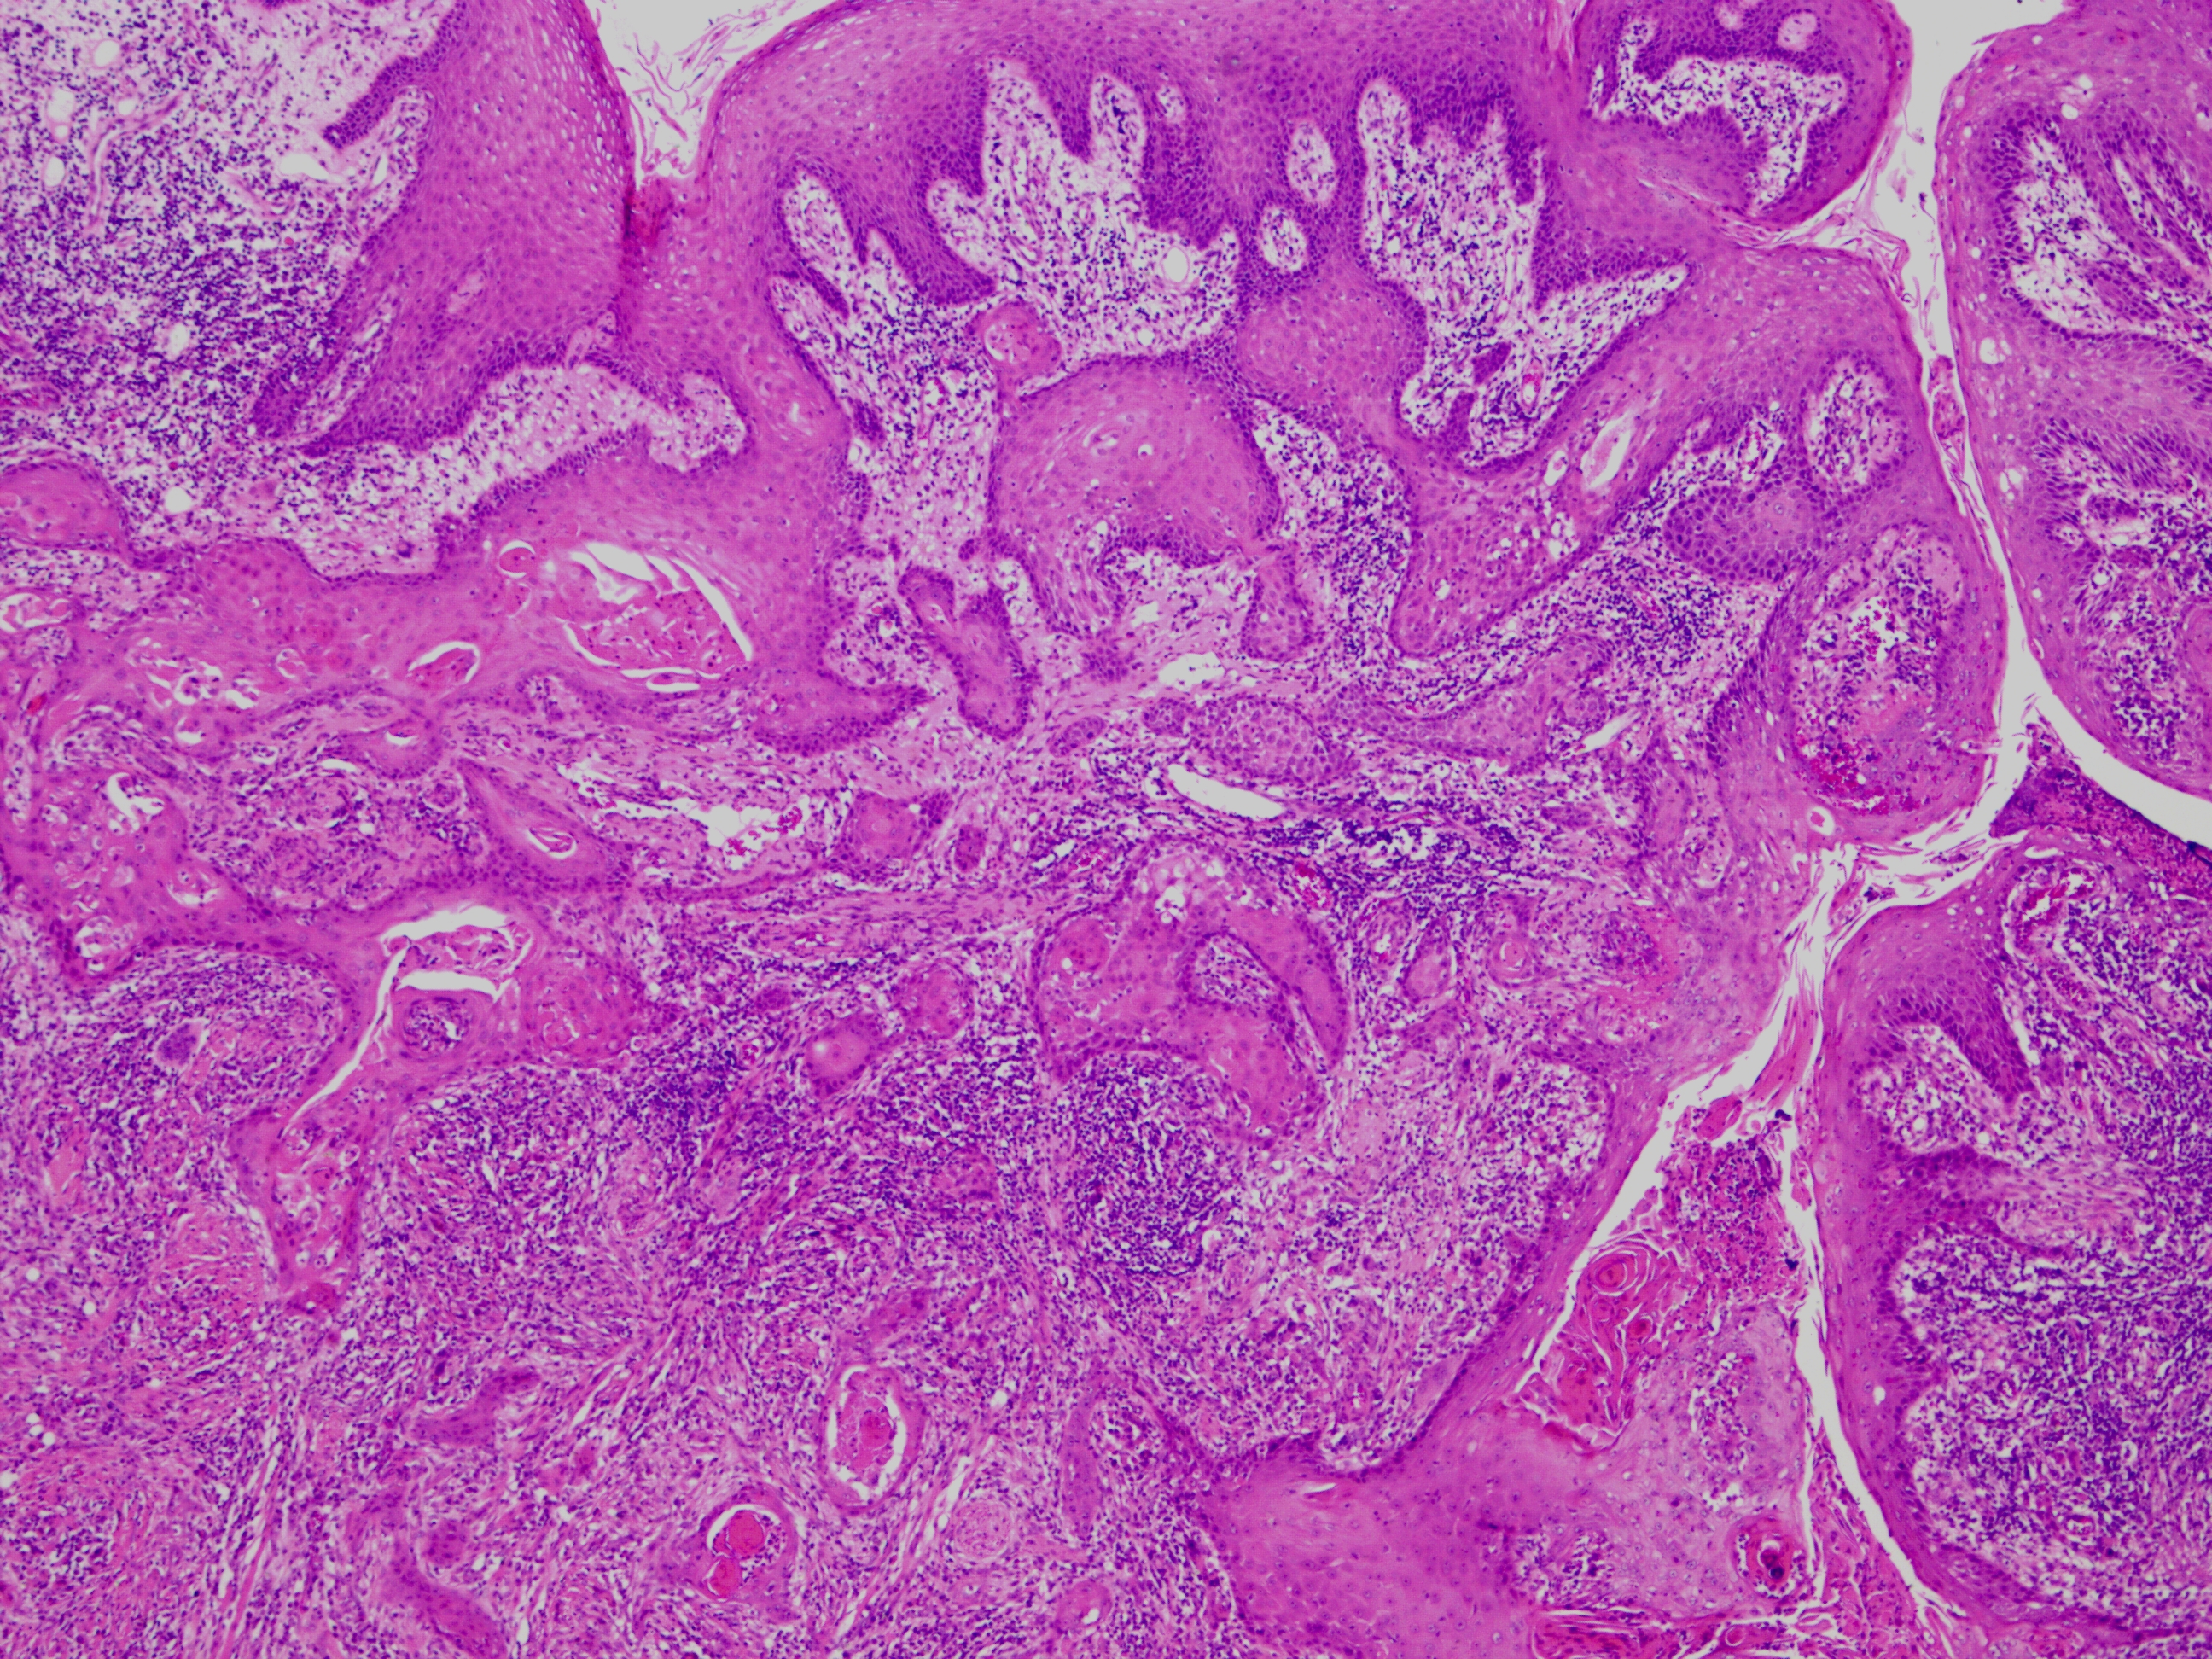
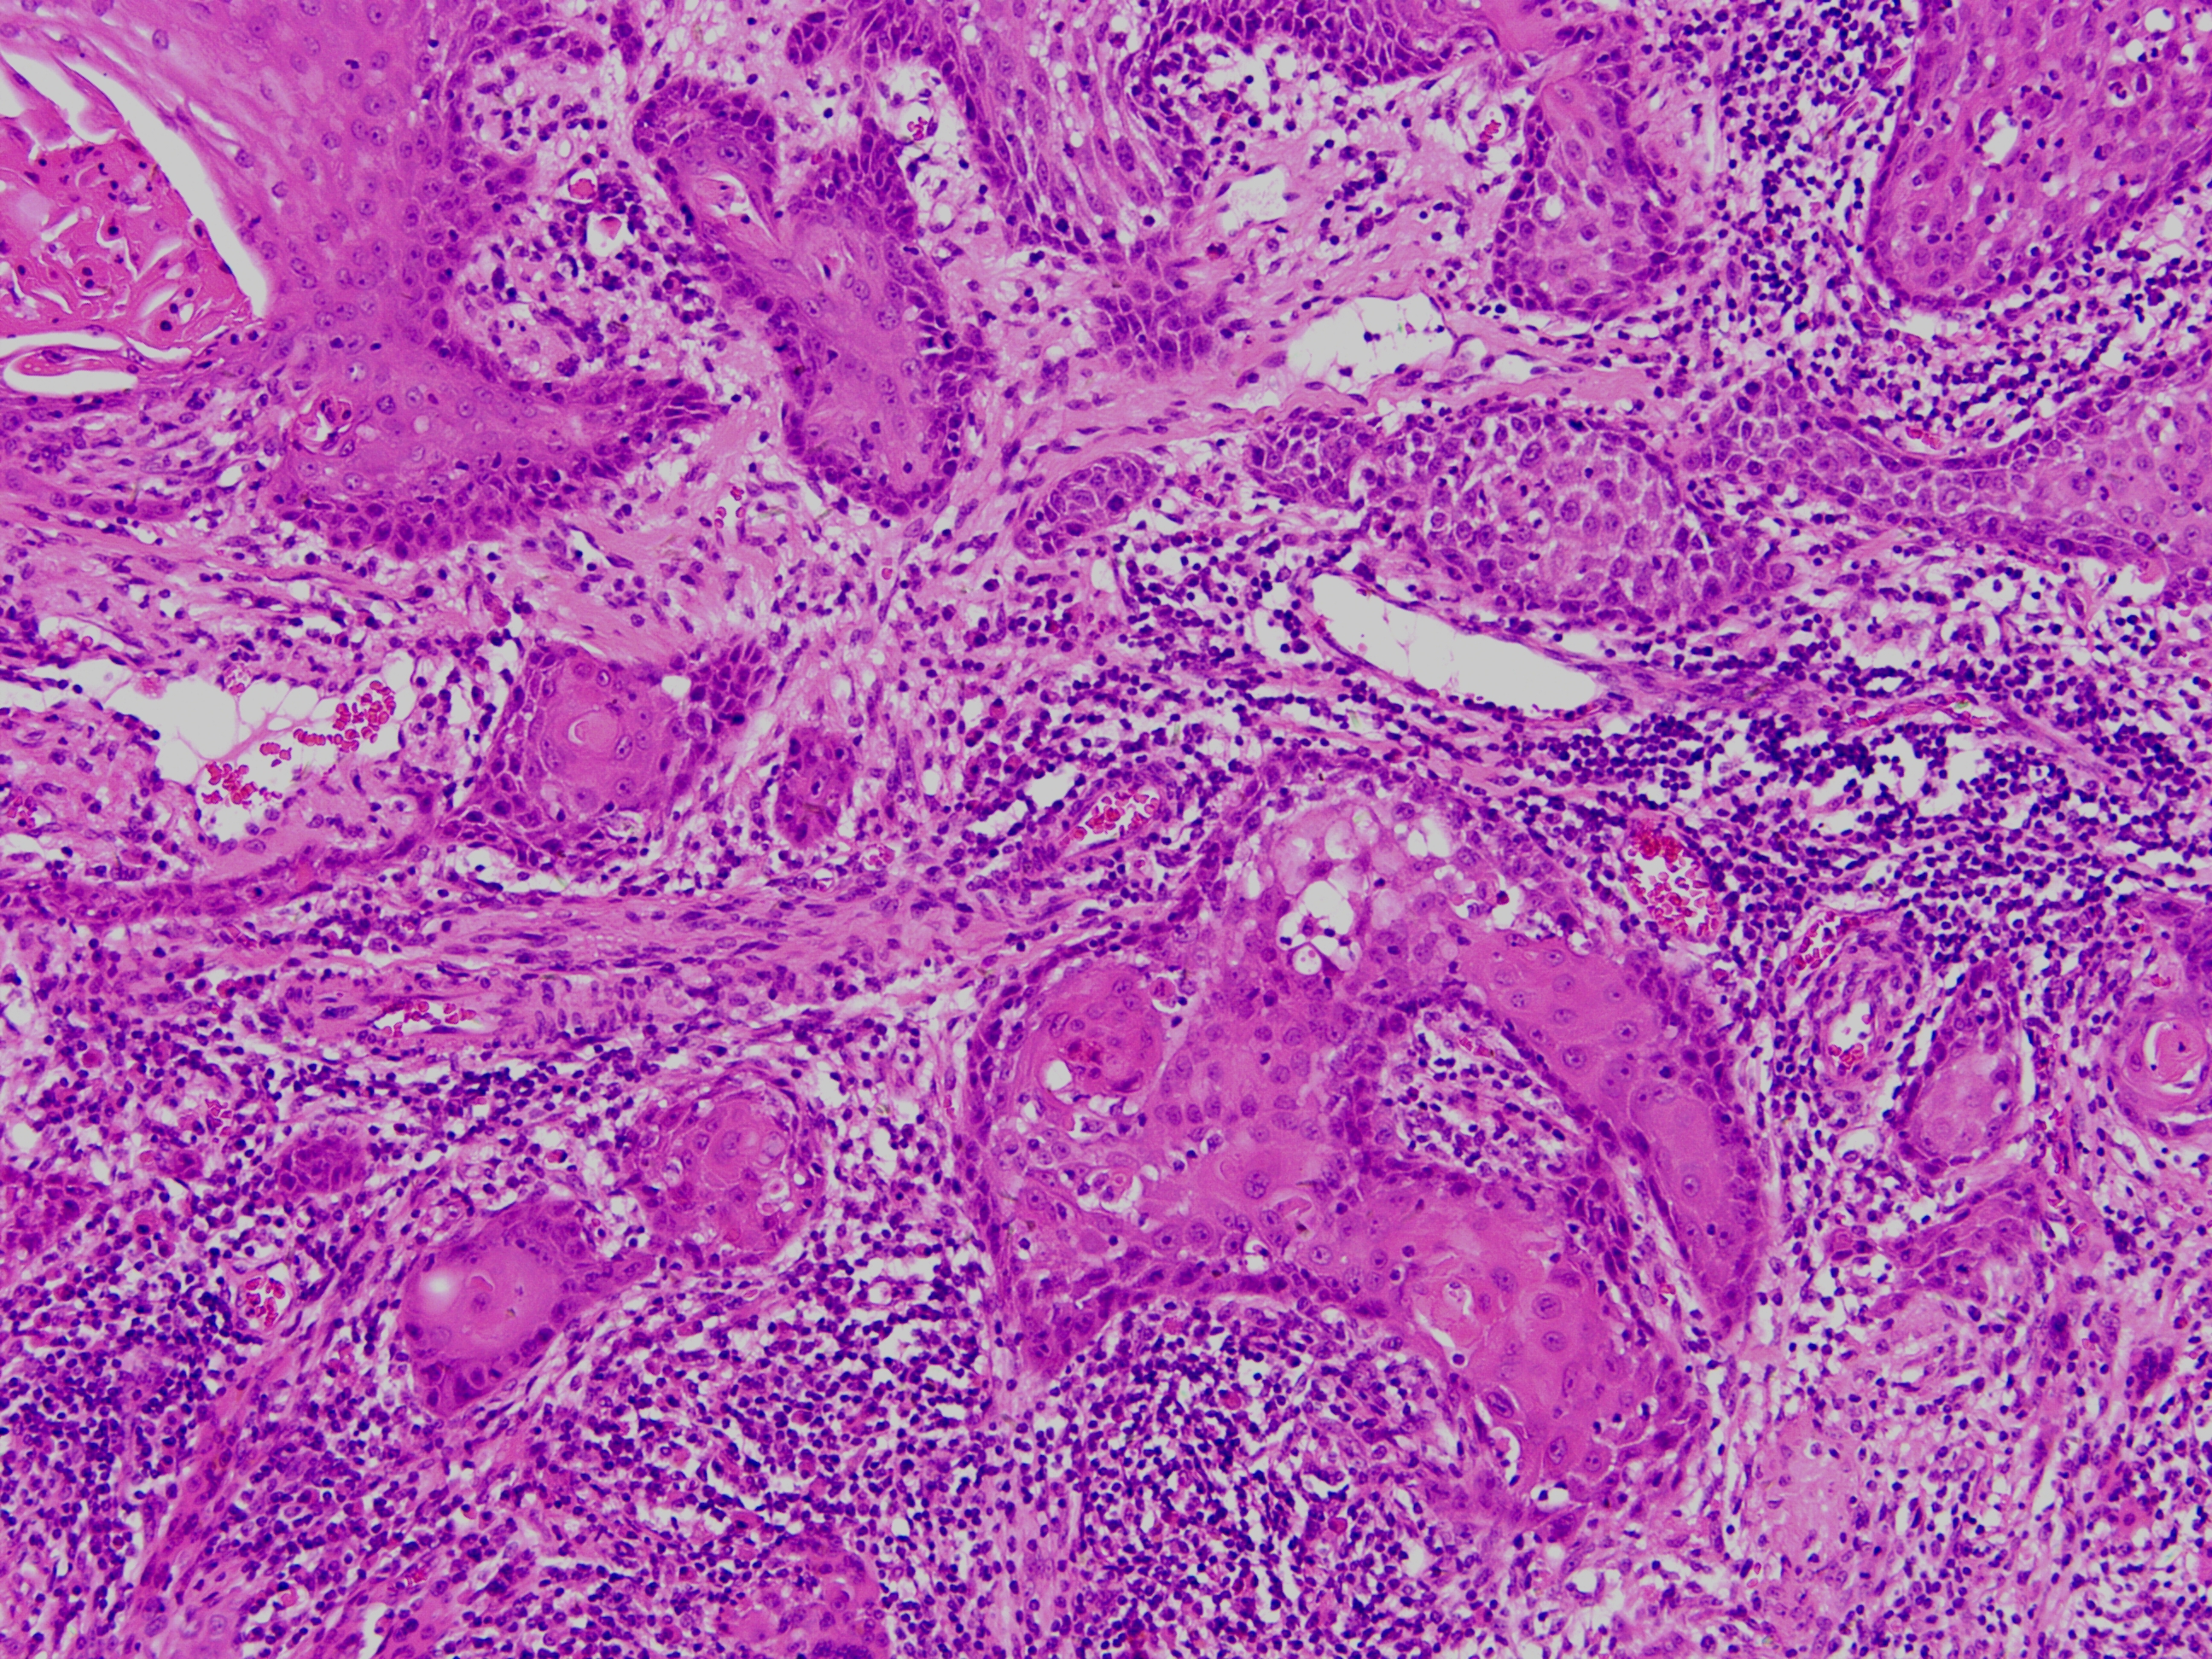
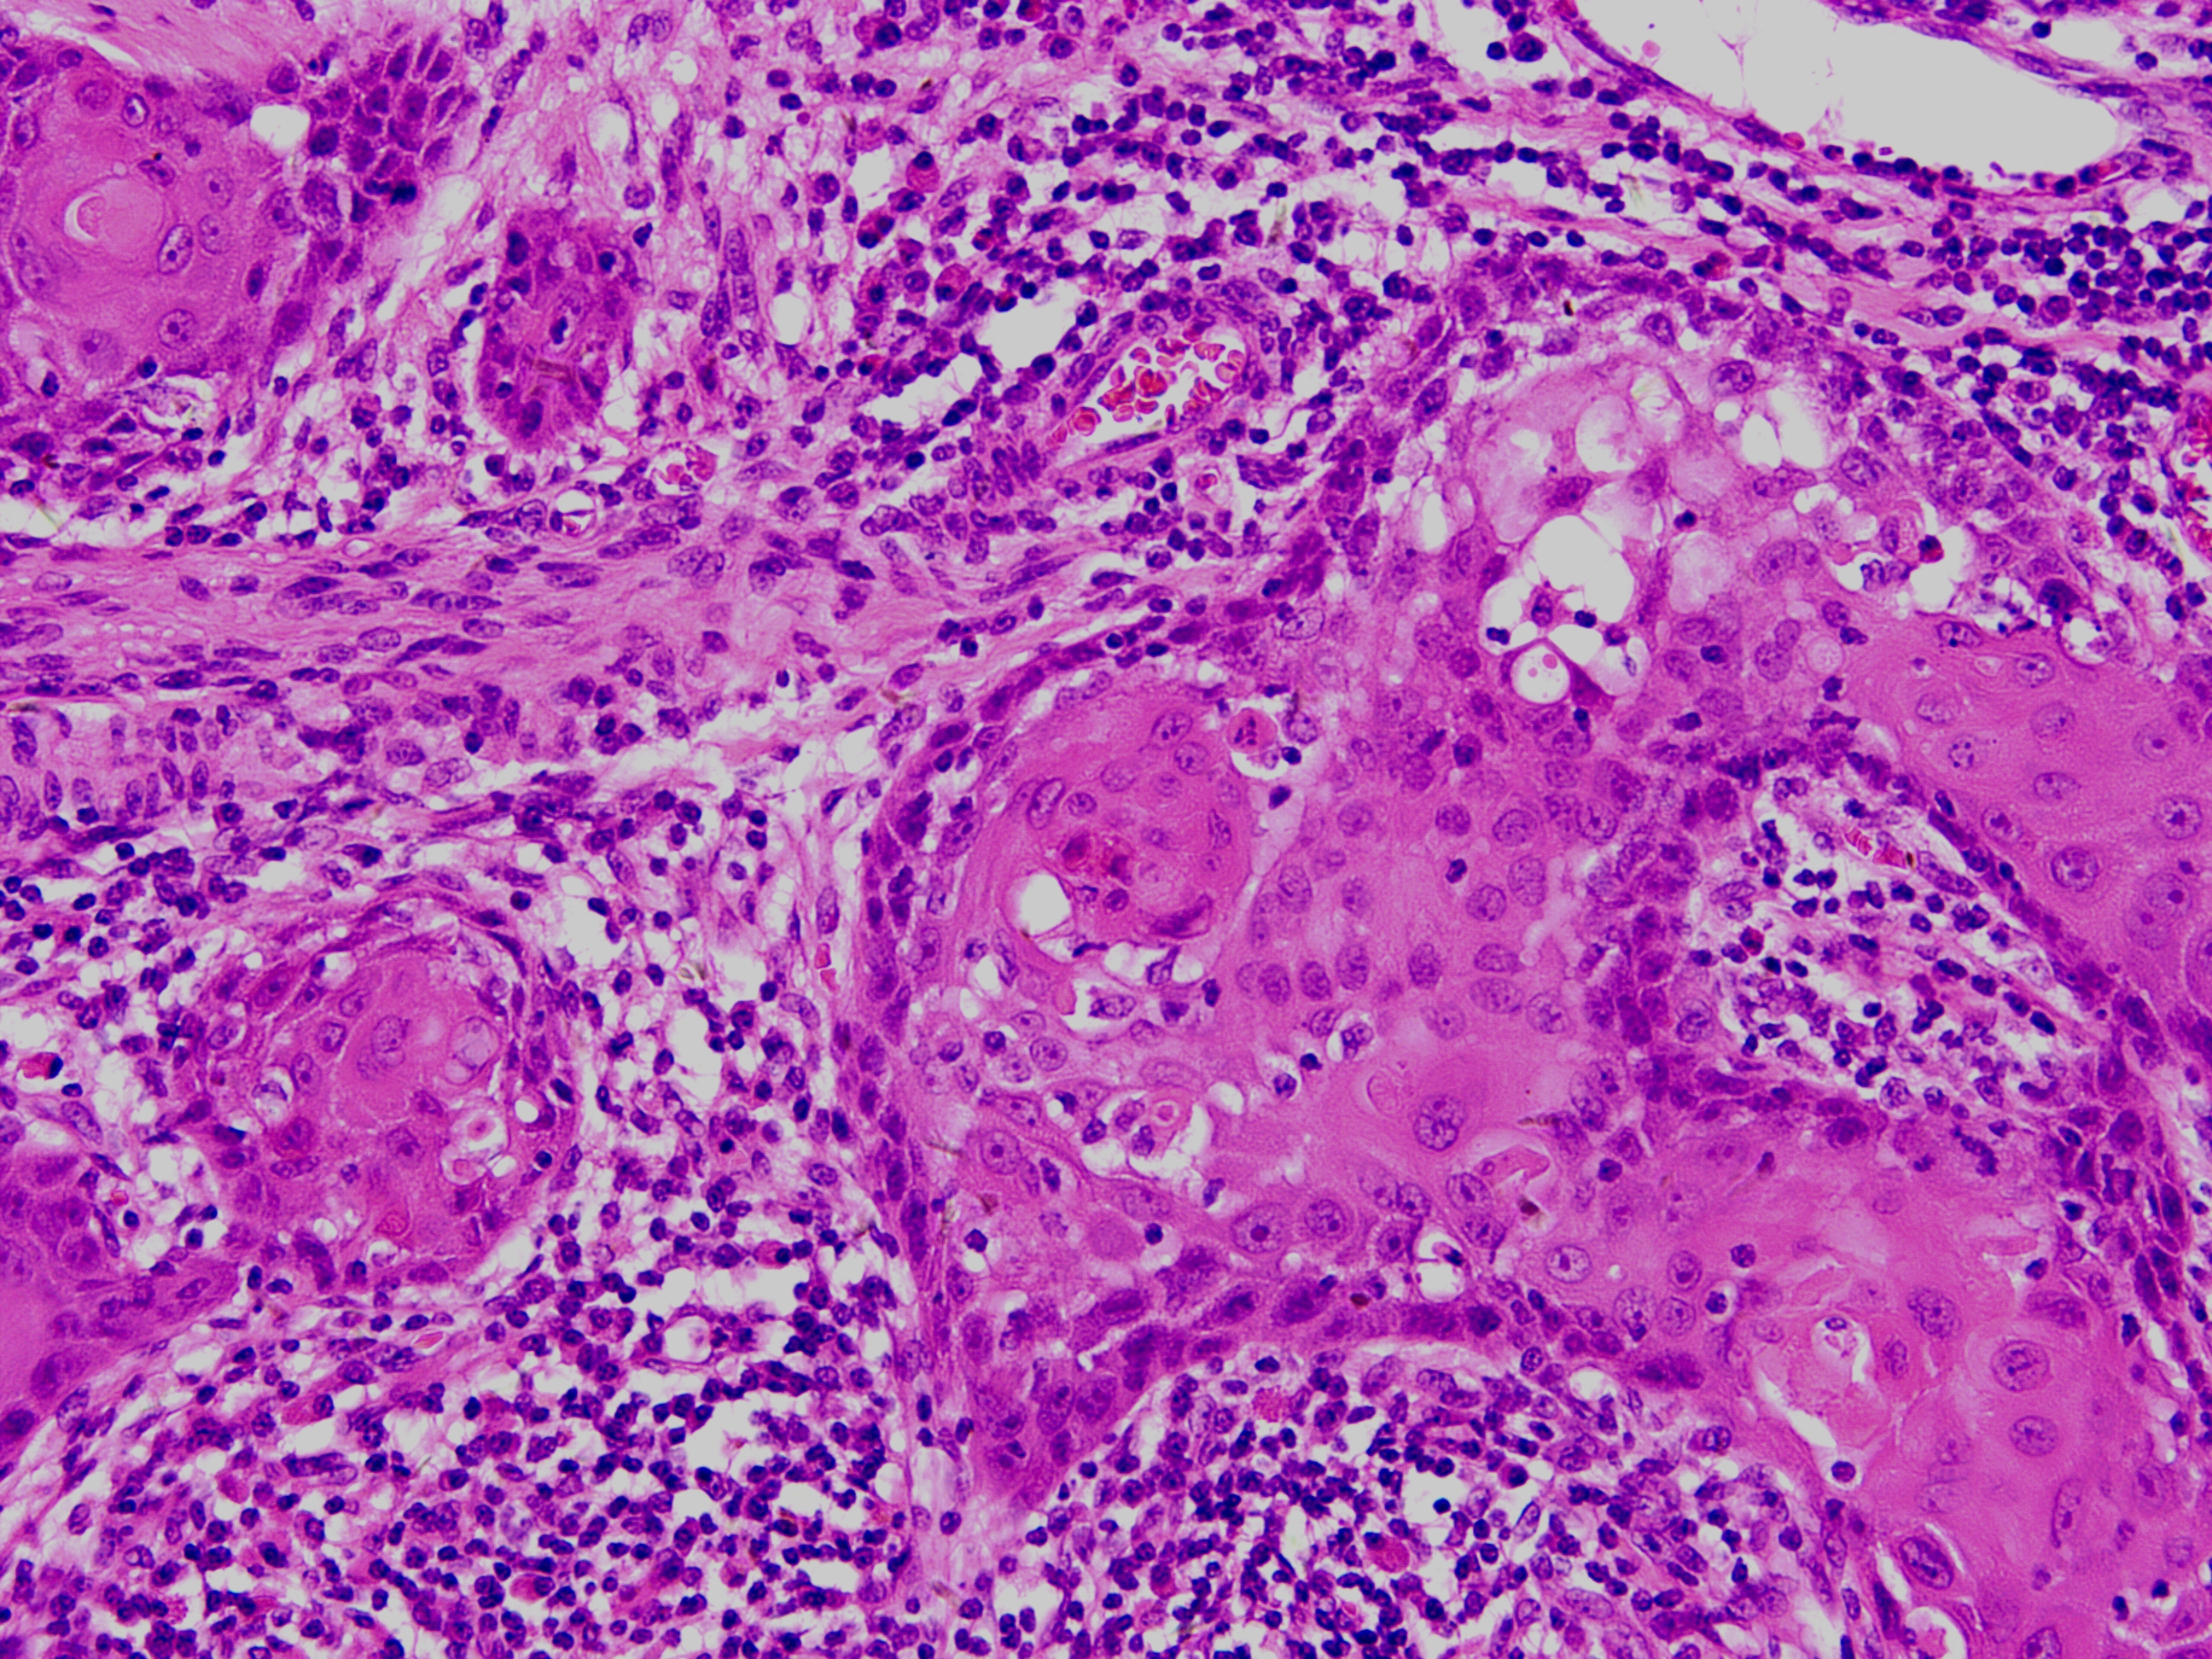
Formalin-fixed, paraffin-embedded tissue from the tongue, stained with H&E; three microscope photos from the center of the lesion at ×40, ×100 and ×200, in that order.
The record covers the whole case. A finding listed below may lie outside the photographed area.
The tumor was diagnosed as moderately differentiated squamous cell carcinoma of the tongue. The record shows no vascular invasion, perineural invasion (PNI) or regional lymph node metastasis. The resection margin was clear of tumor.